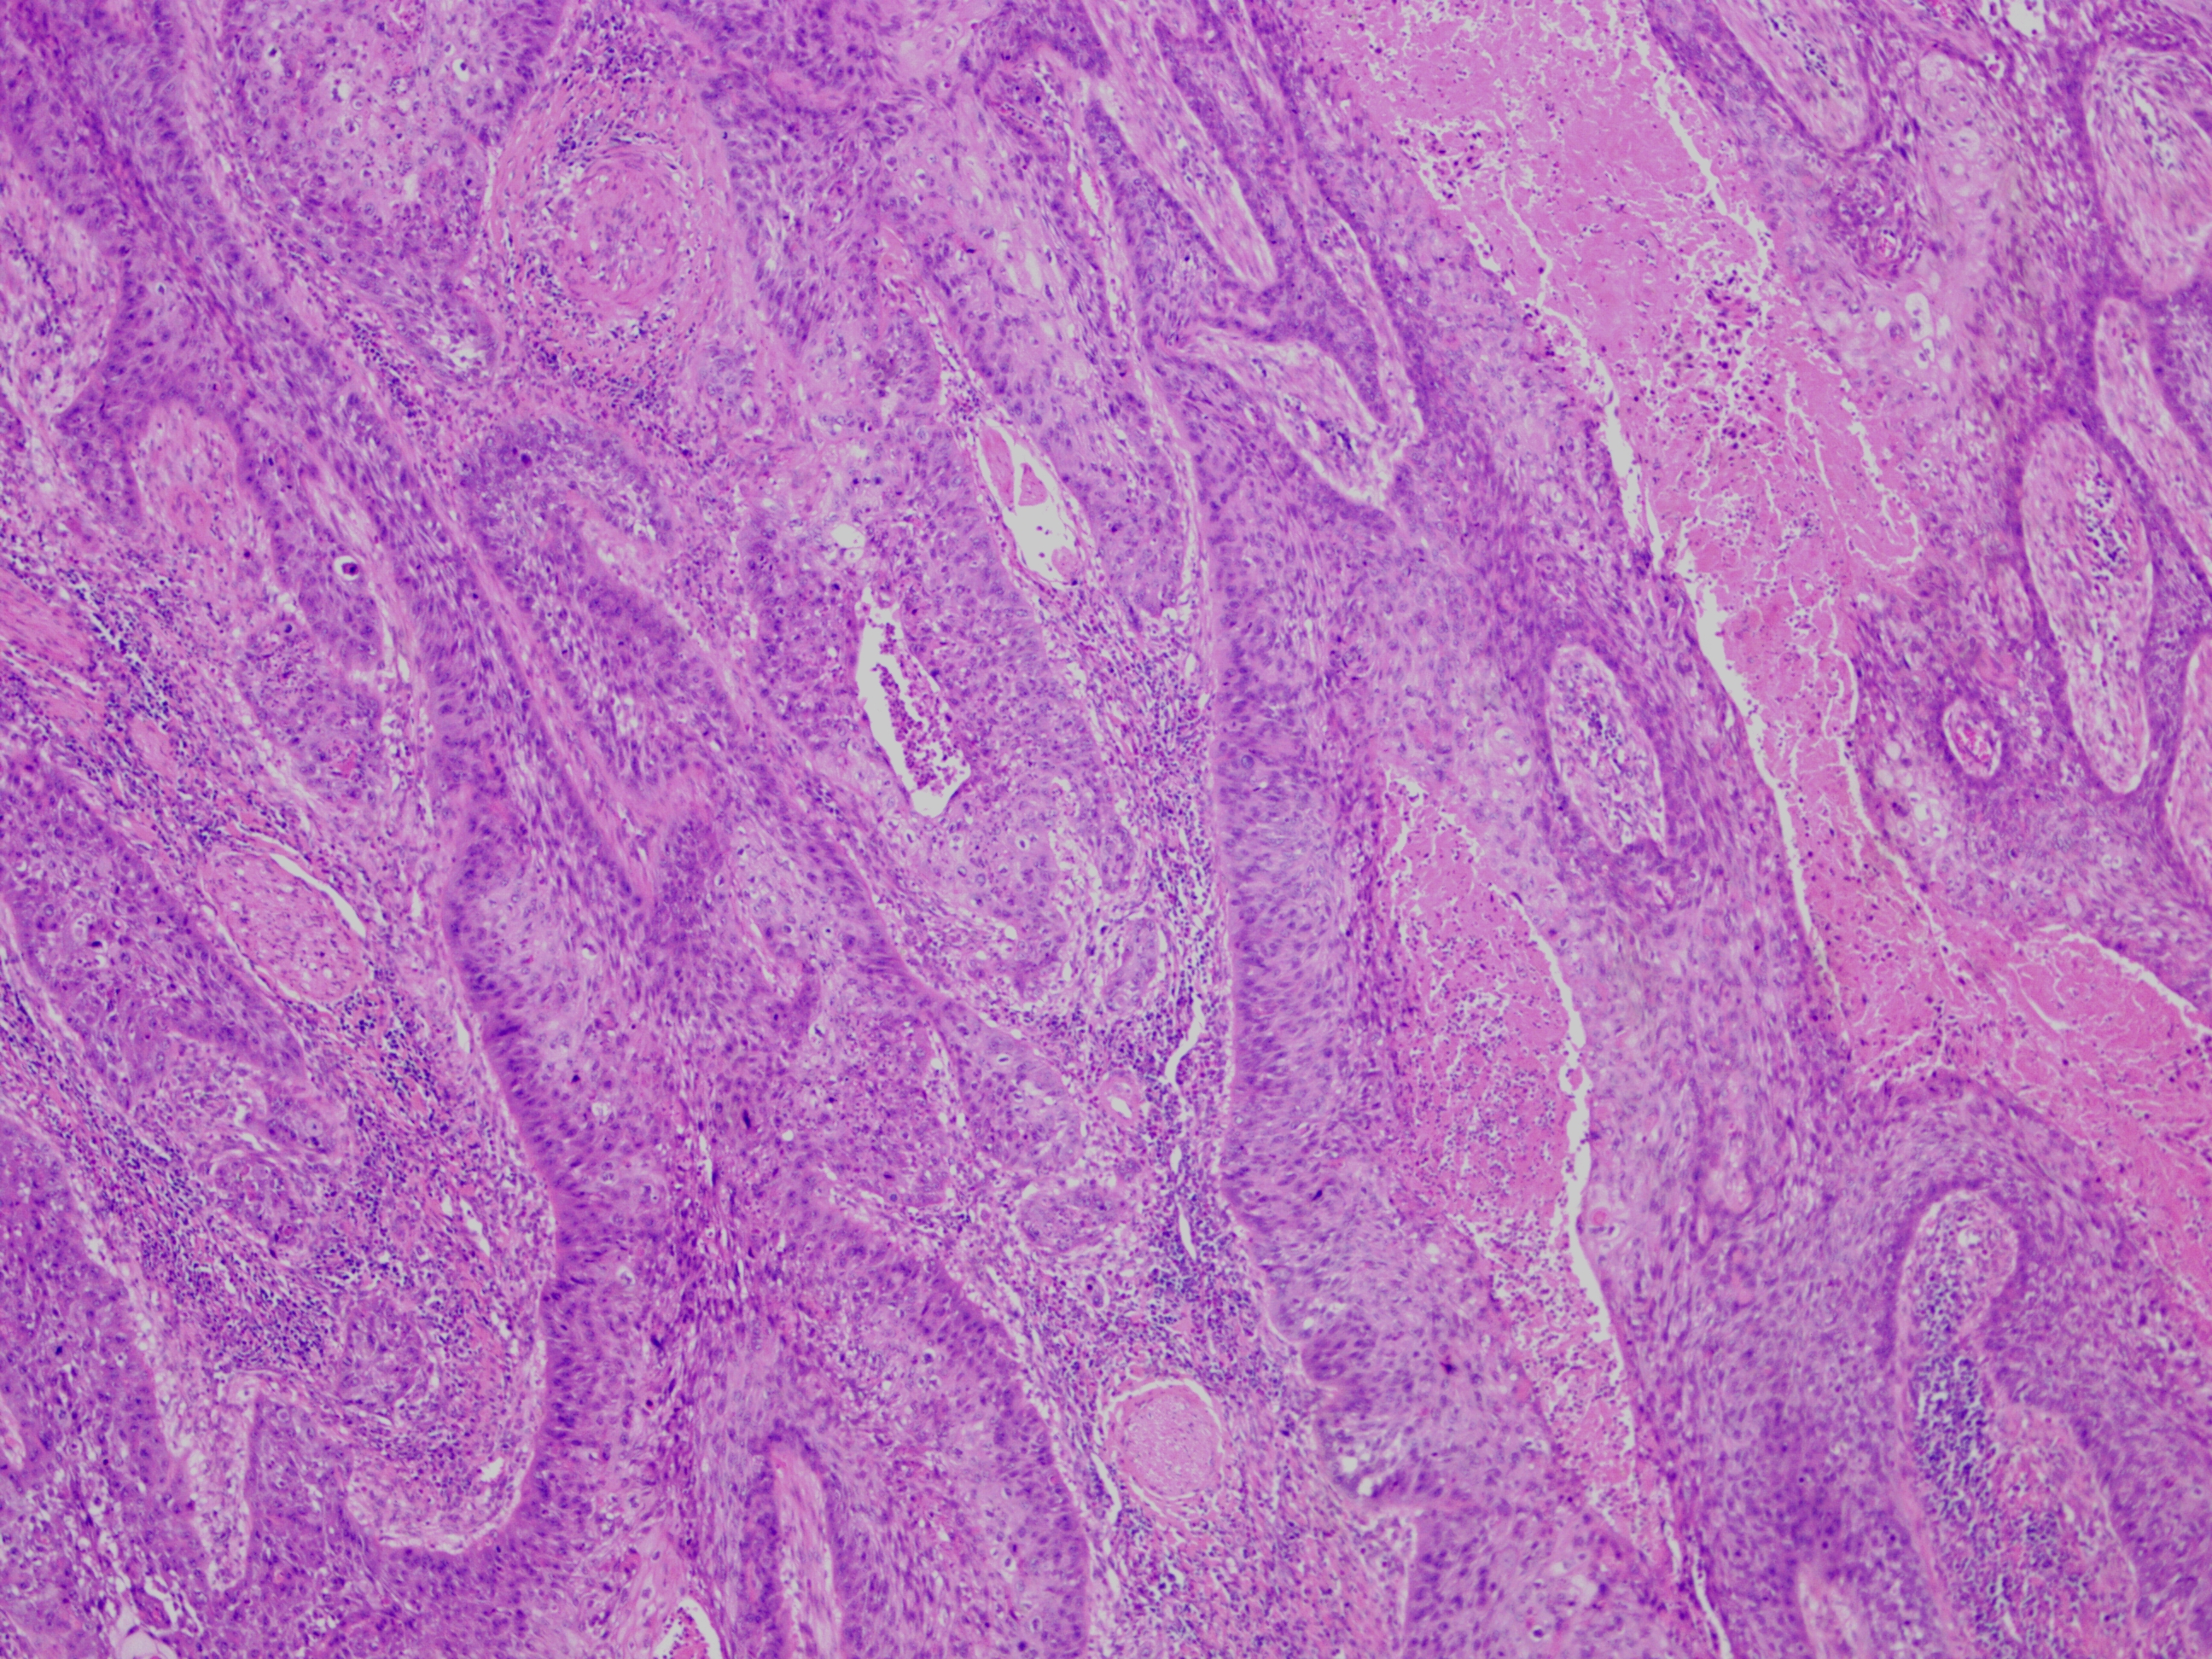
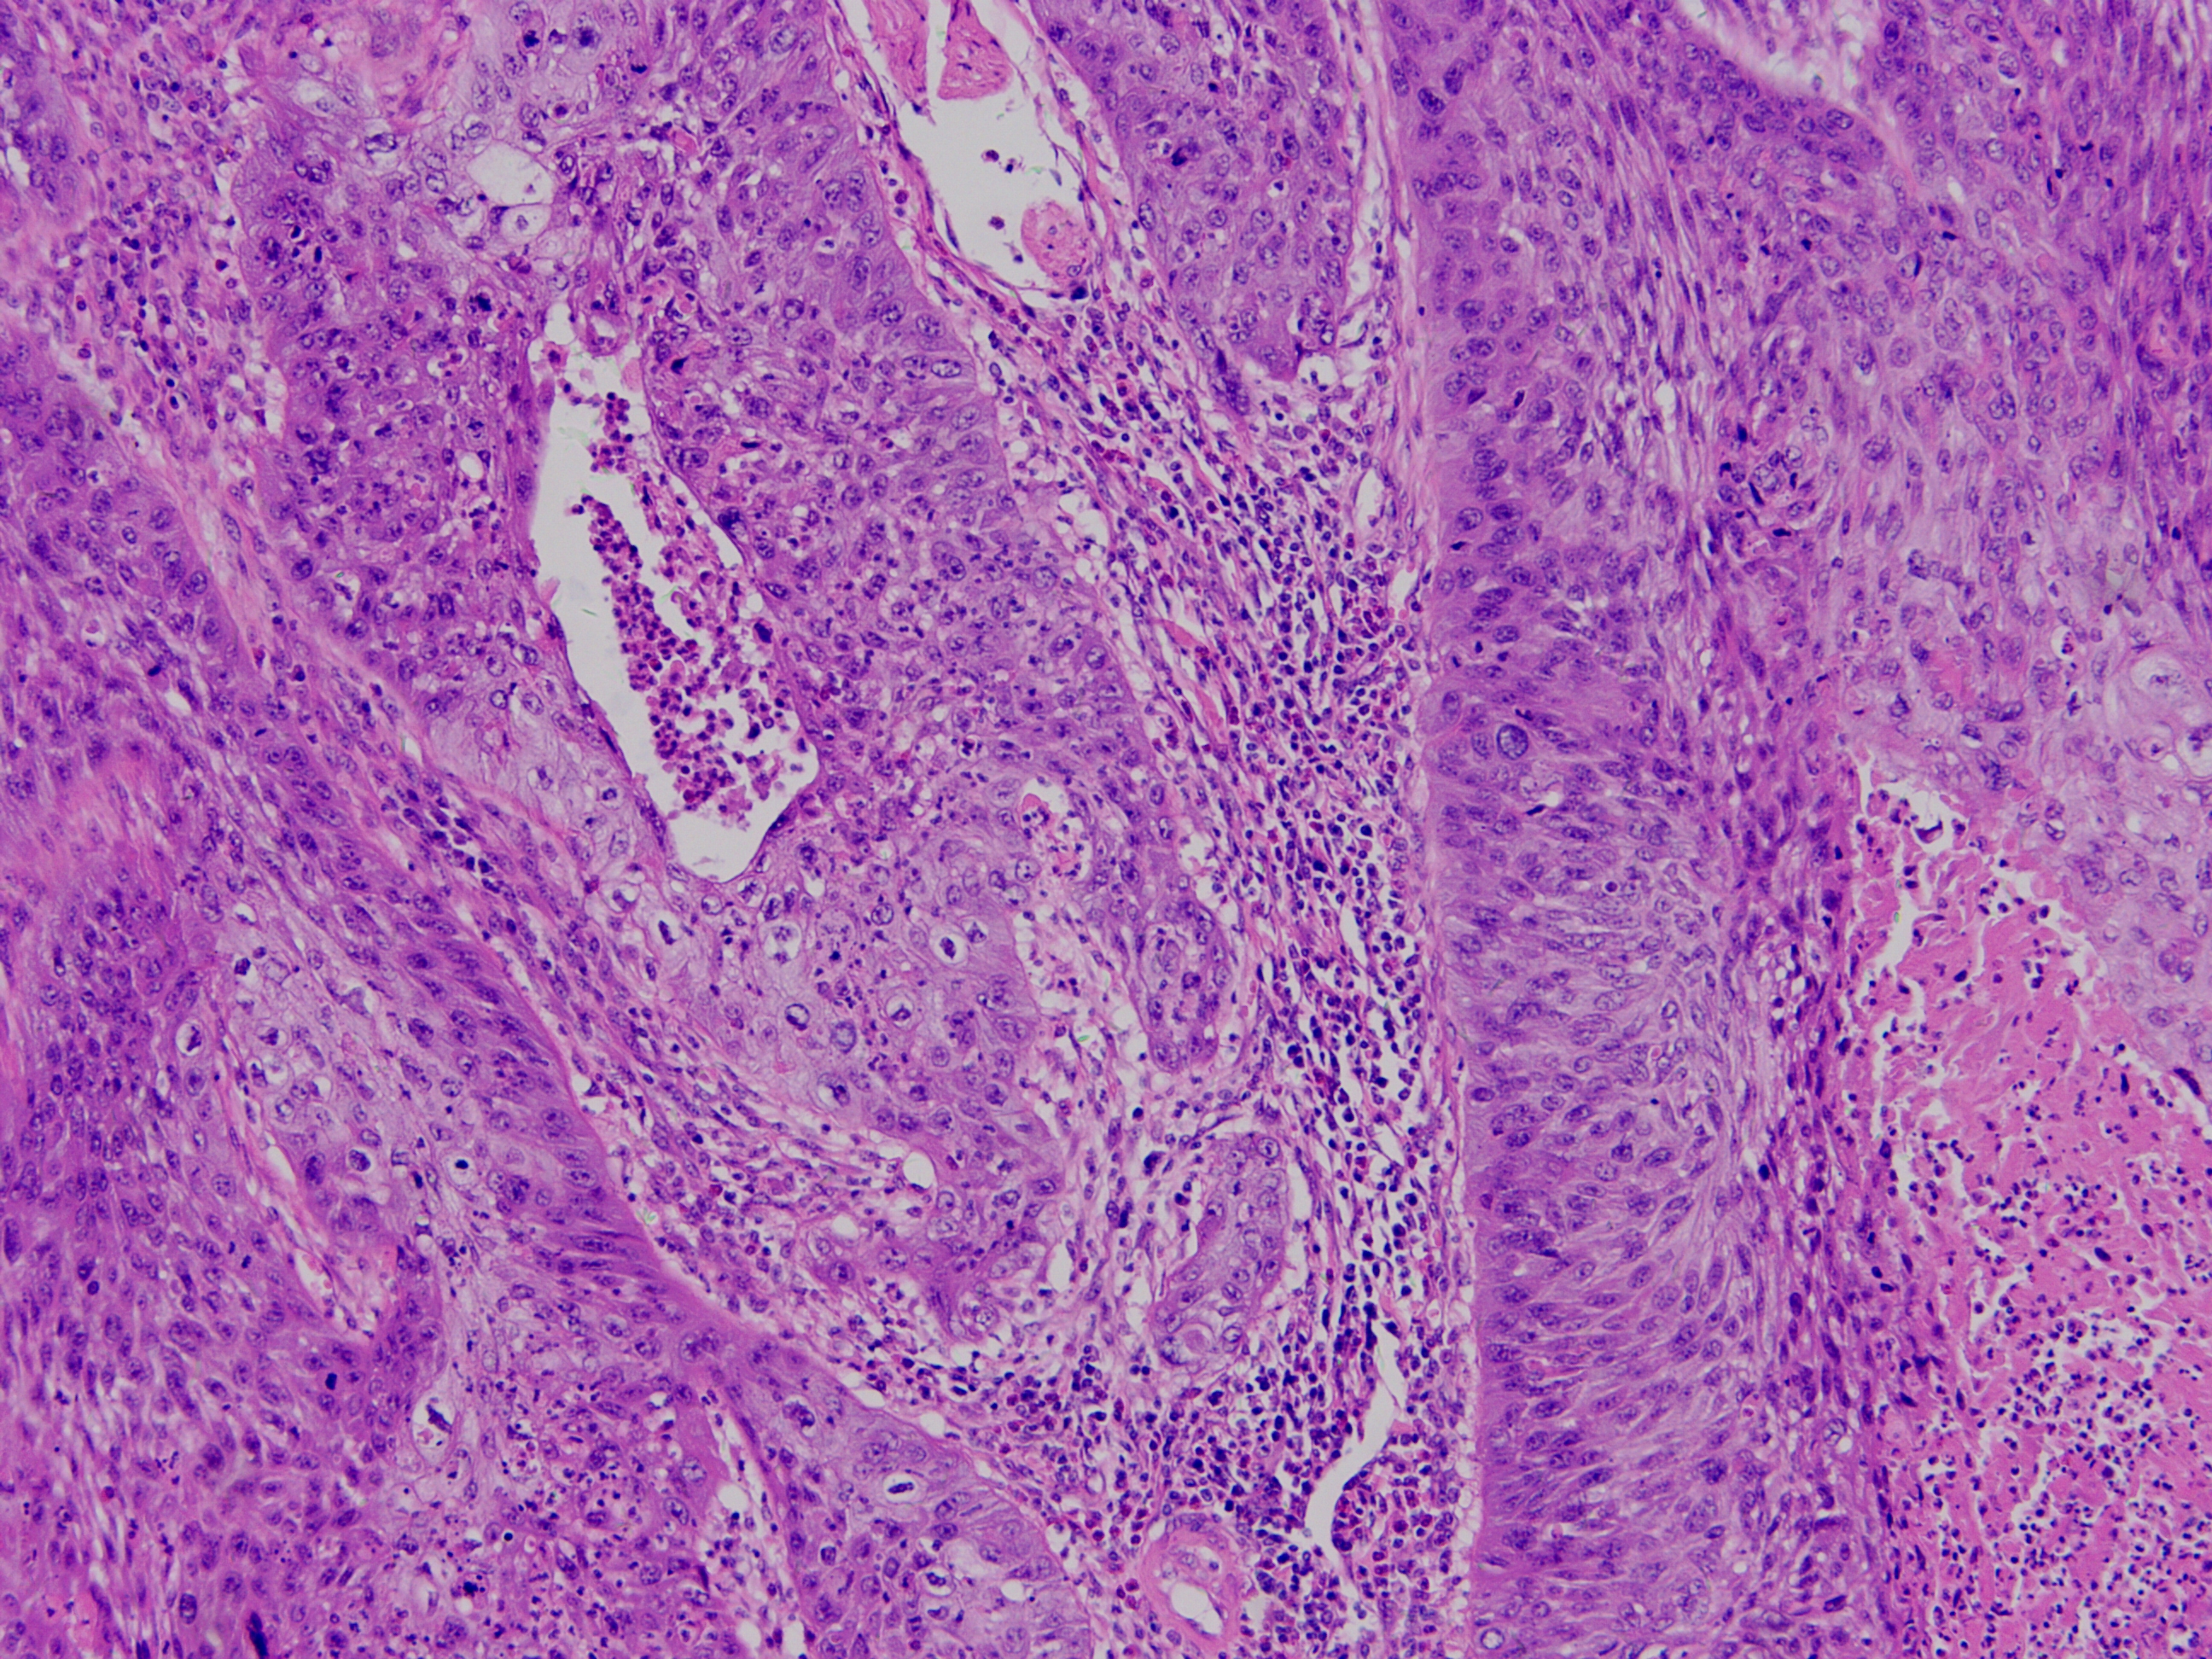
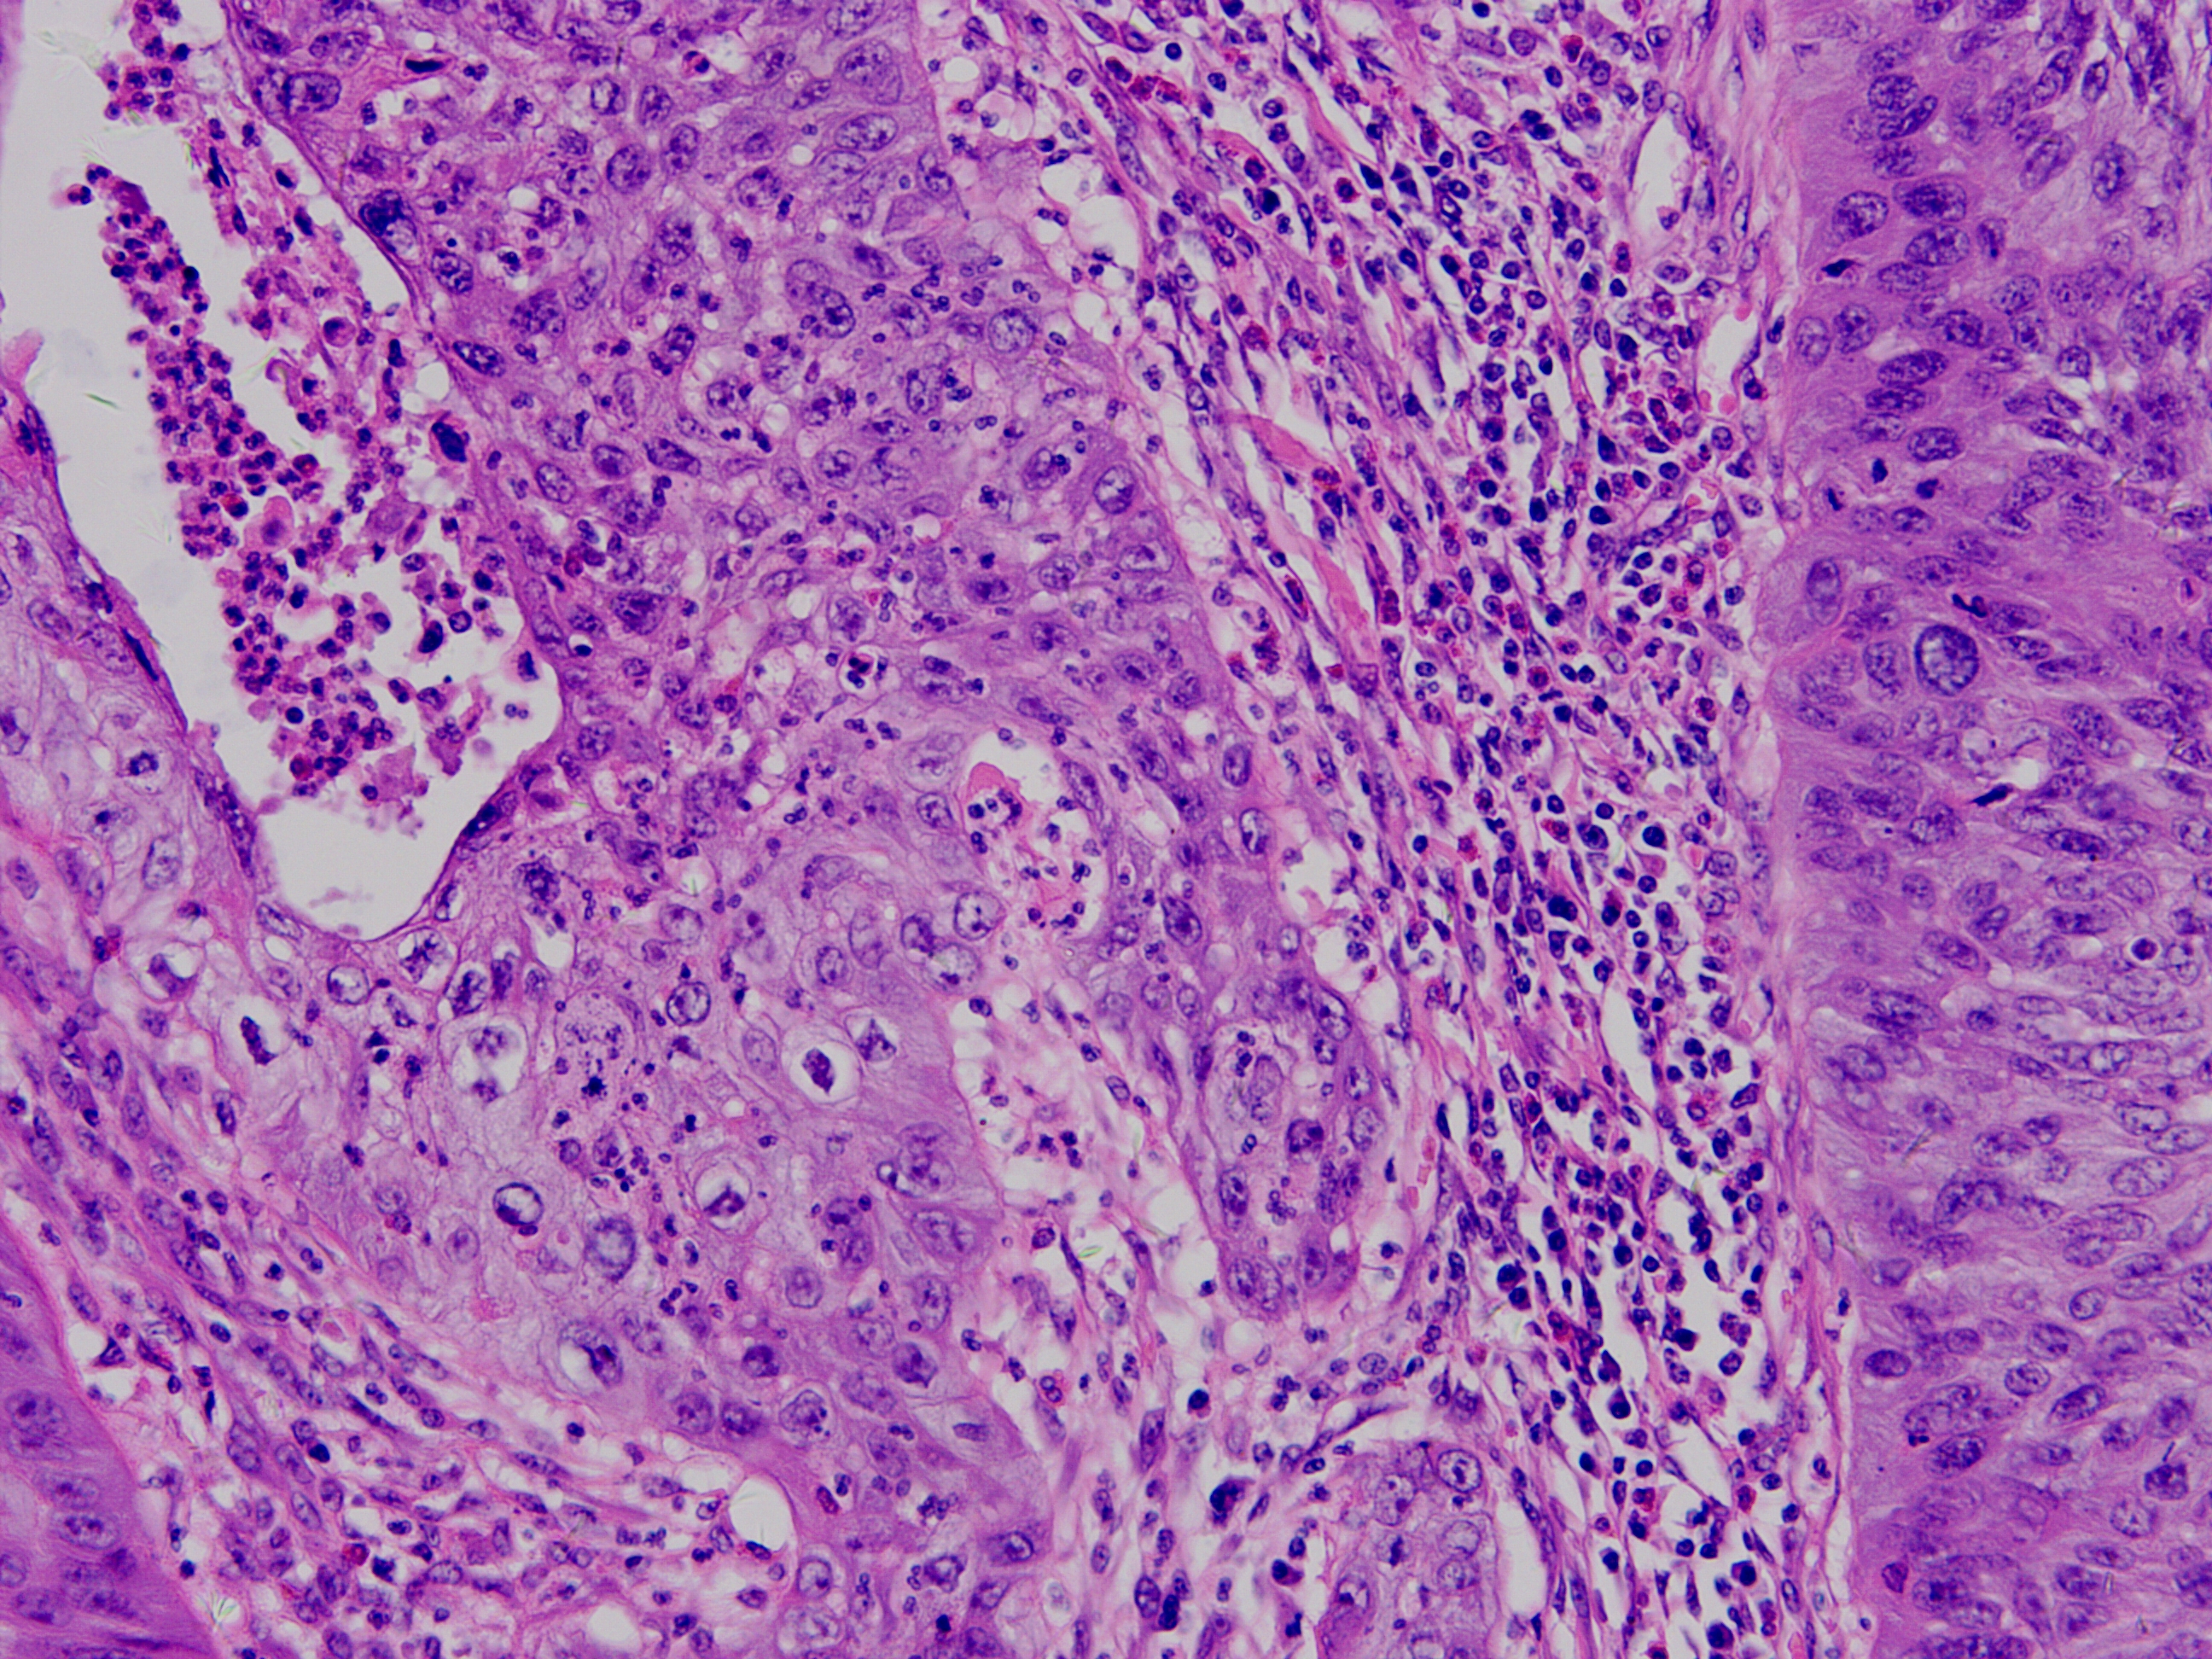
Hematoxylin and eosin section from the buccal mucosa, with the central part of the tumor photographed through the microscope with objectives of 4×, 10× and 20×, in that order.
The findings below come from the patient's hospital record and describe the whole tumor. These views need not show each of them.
The patient's tumor was reported as squamous cell carcinoma, moderately differentiated. The patient's record lists lymph node metastasis. There is no record of perineural invasion or intravascular tumor emboli. The record gives the surgical margin as clear of tumor.